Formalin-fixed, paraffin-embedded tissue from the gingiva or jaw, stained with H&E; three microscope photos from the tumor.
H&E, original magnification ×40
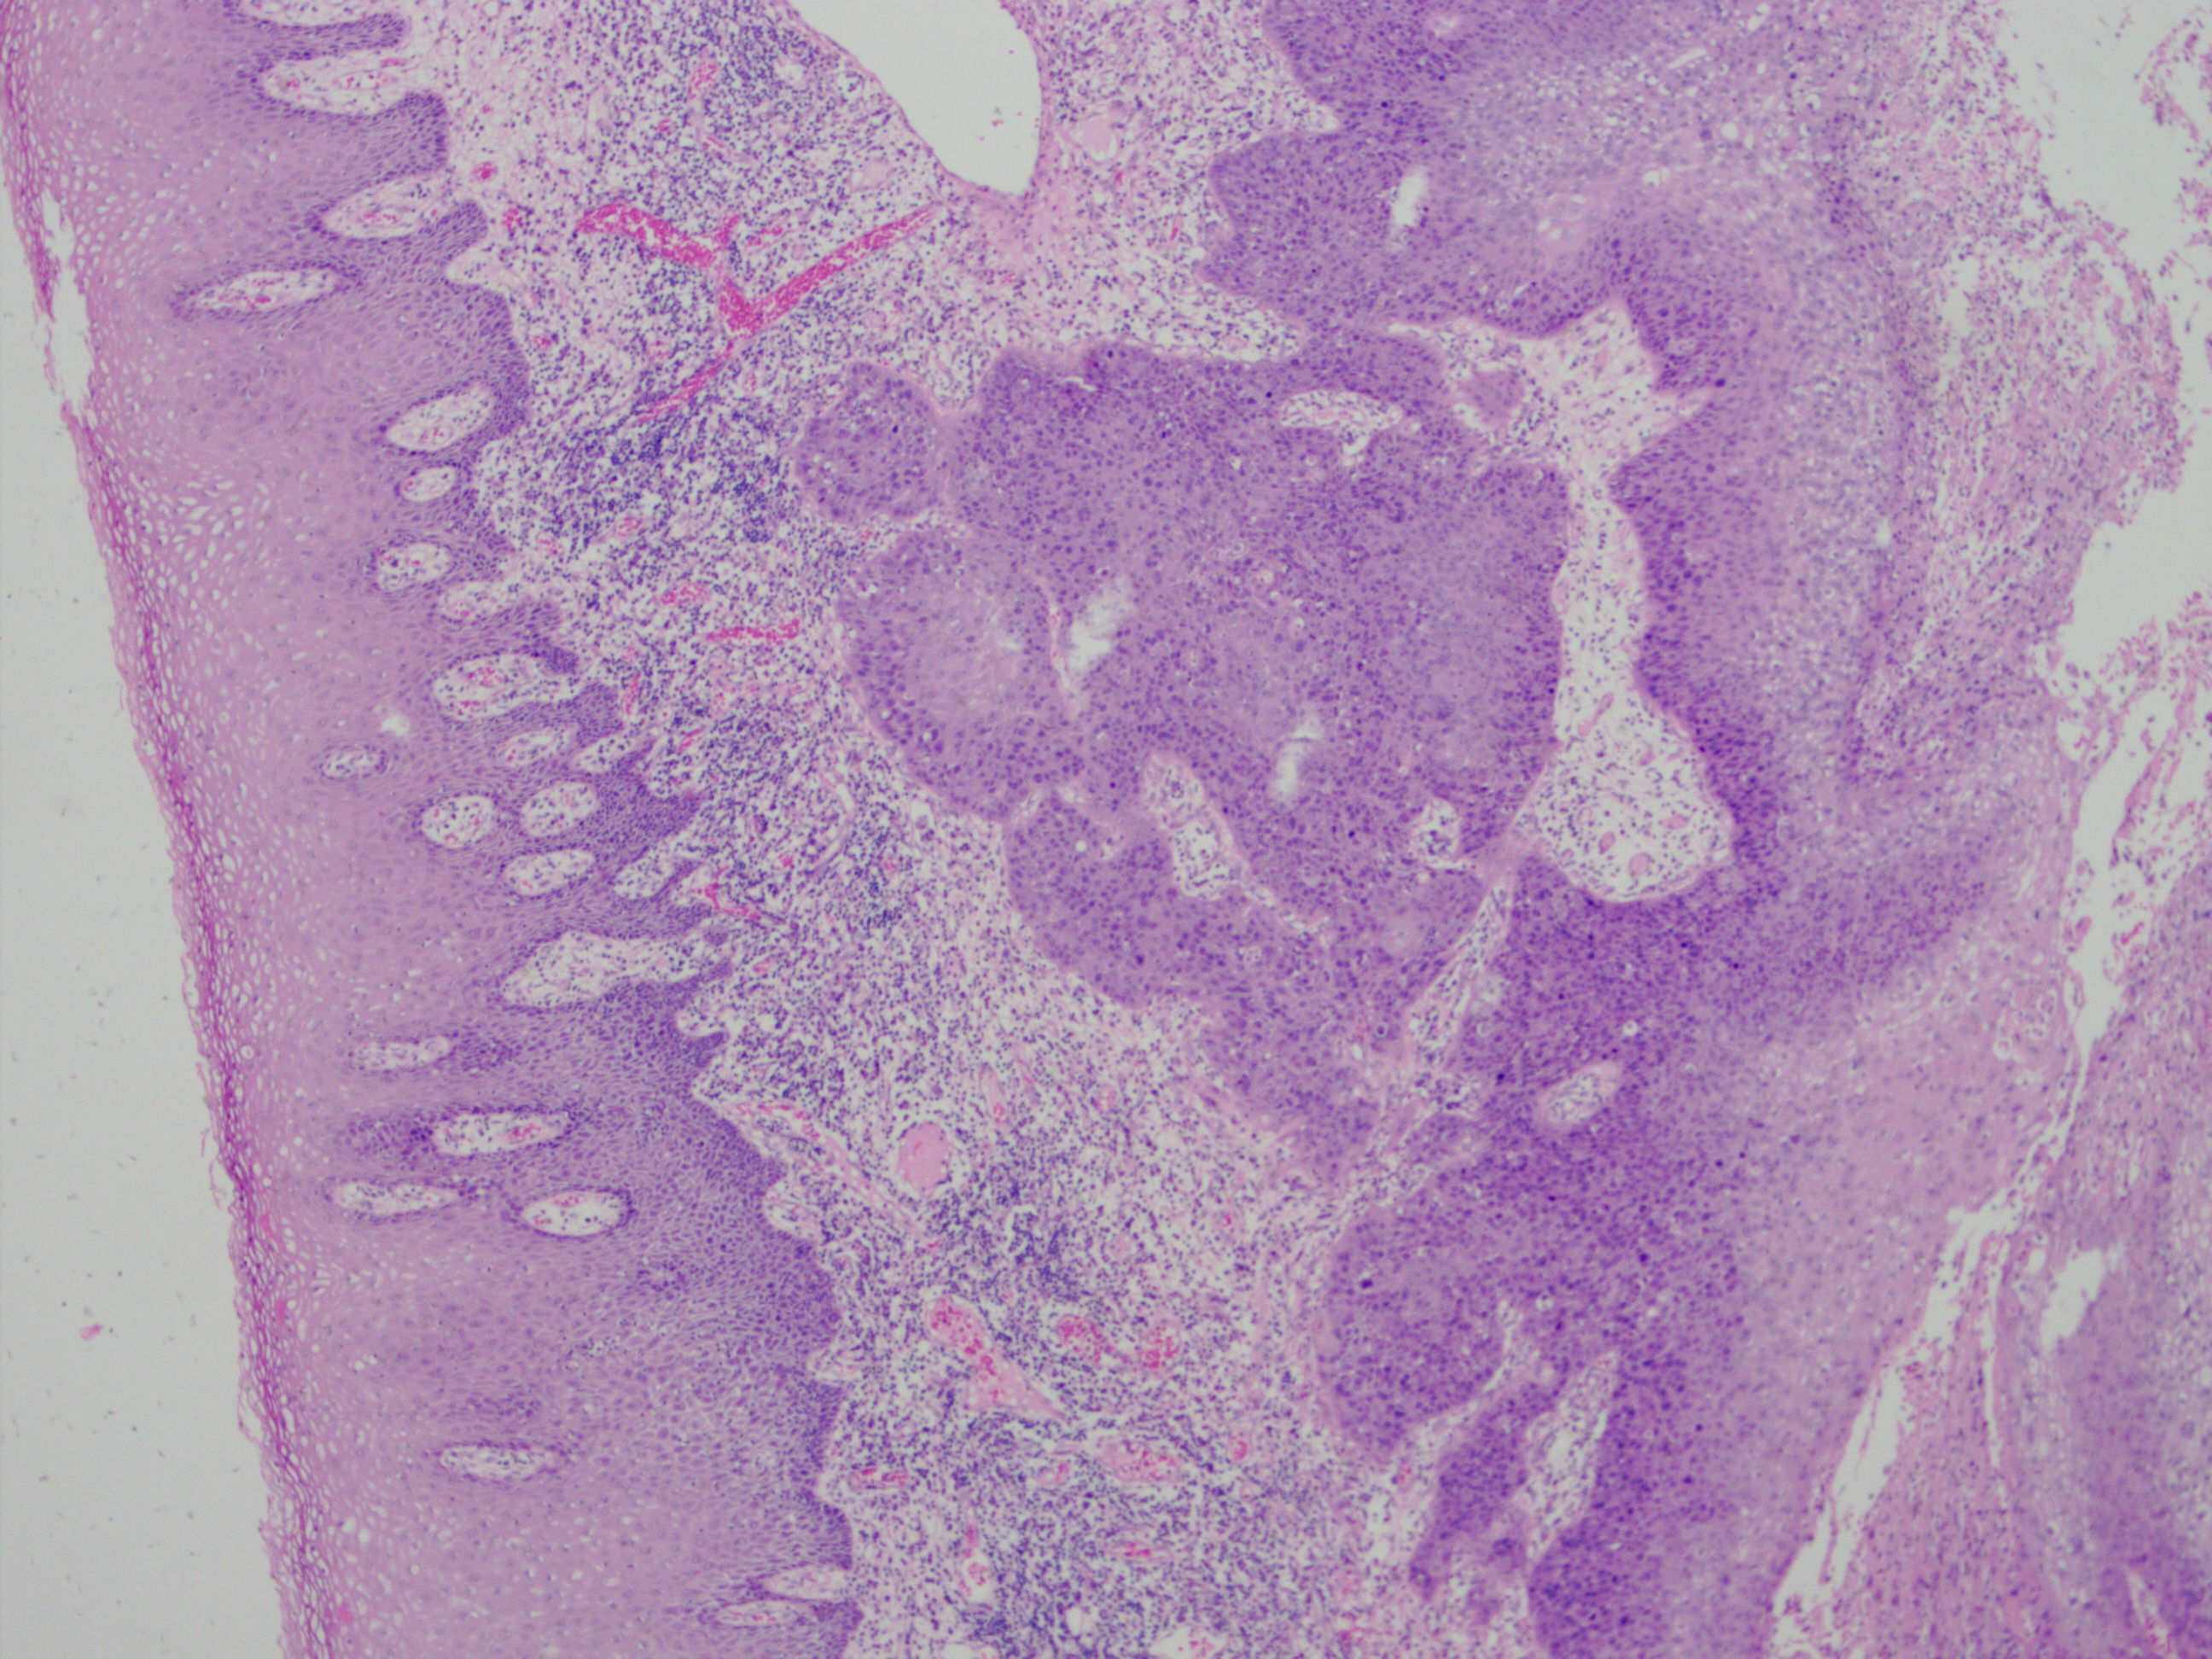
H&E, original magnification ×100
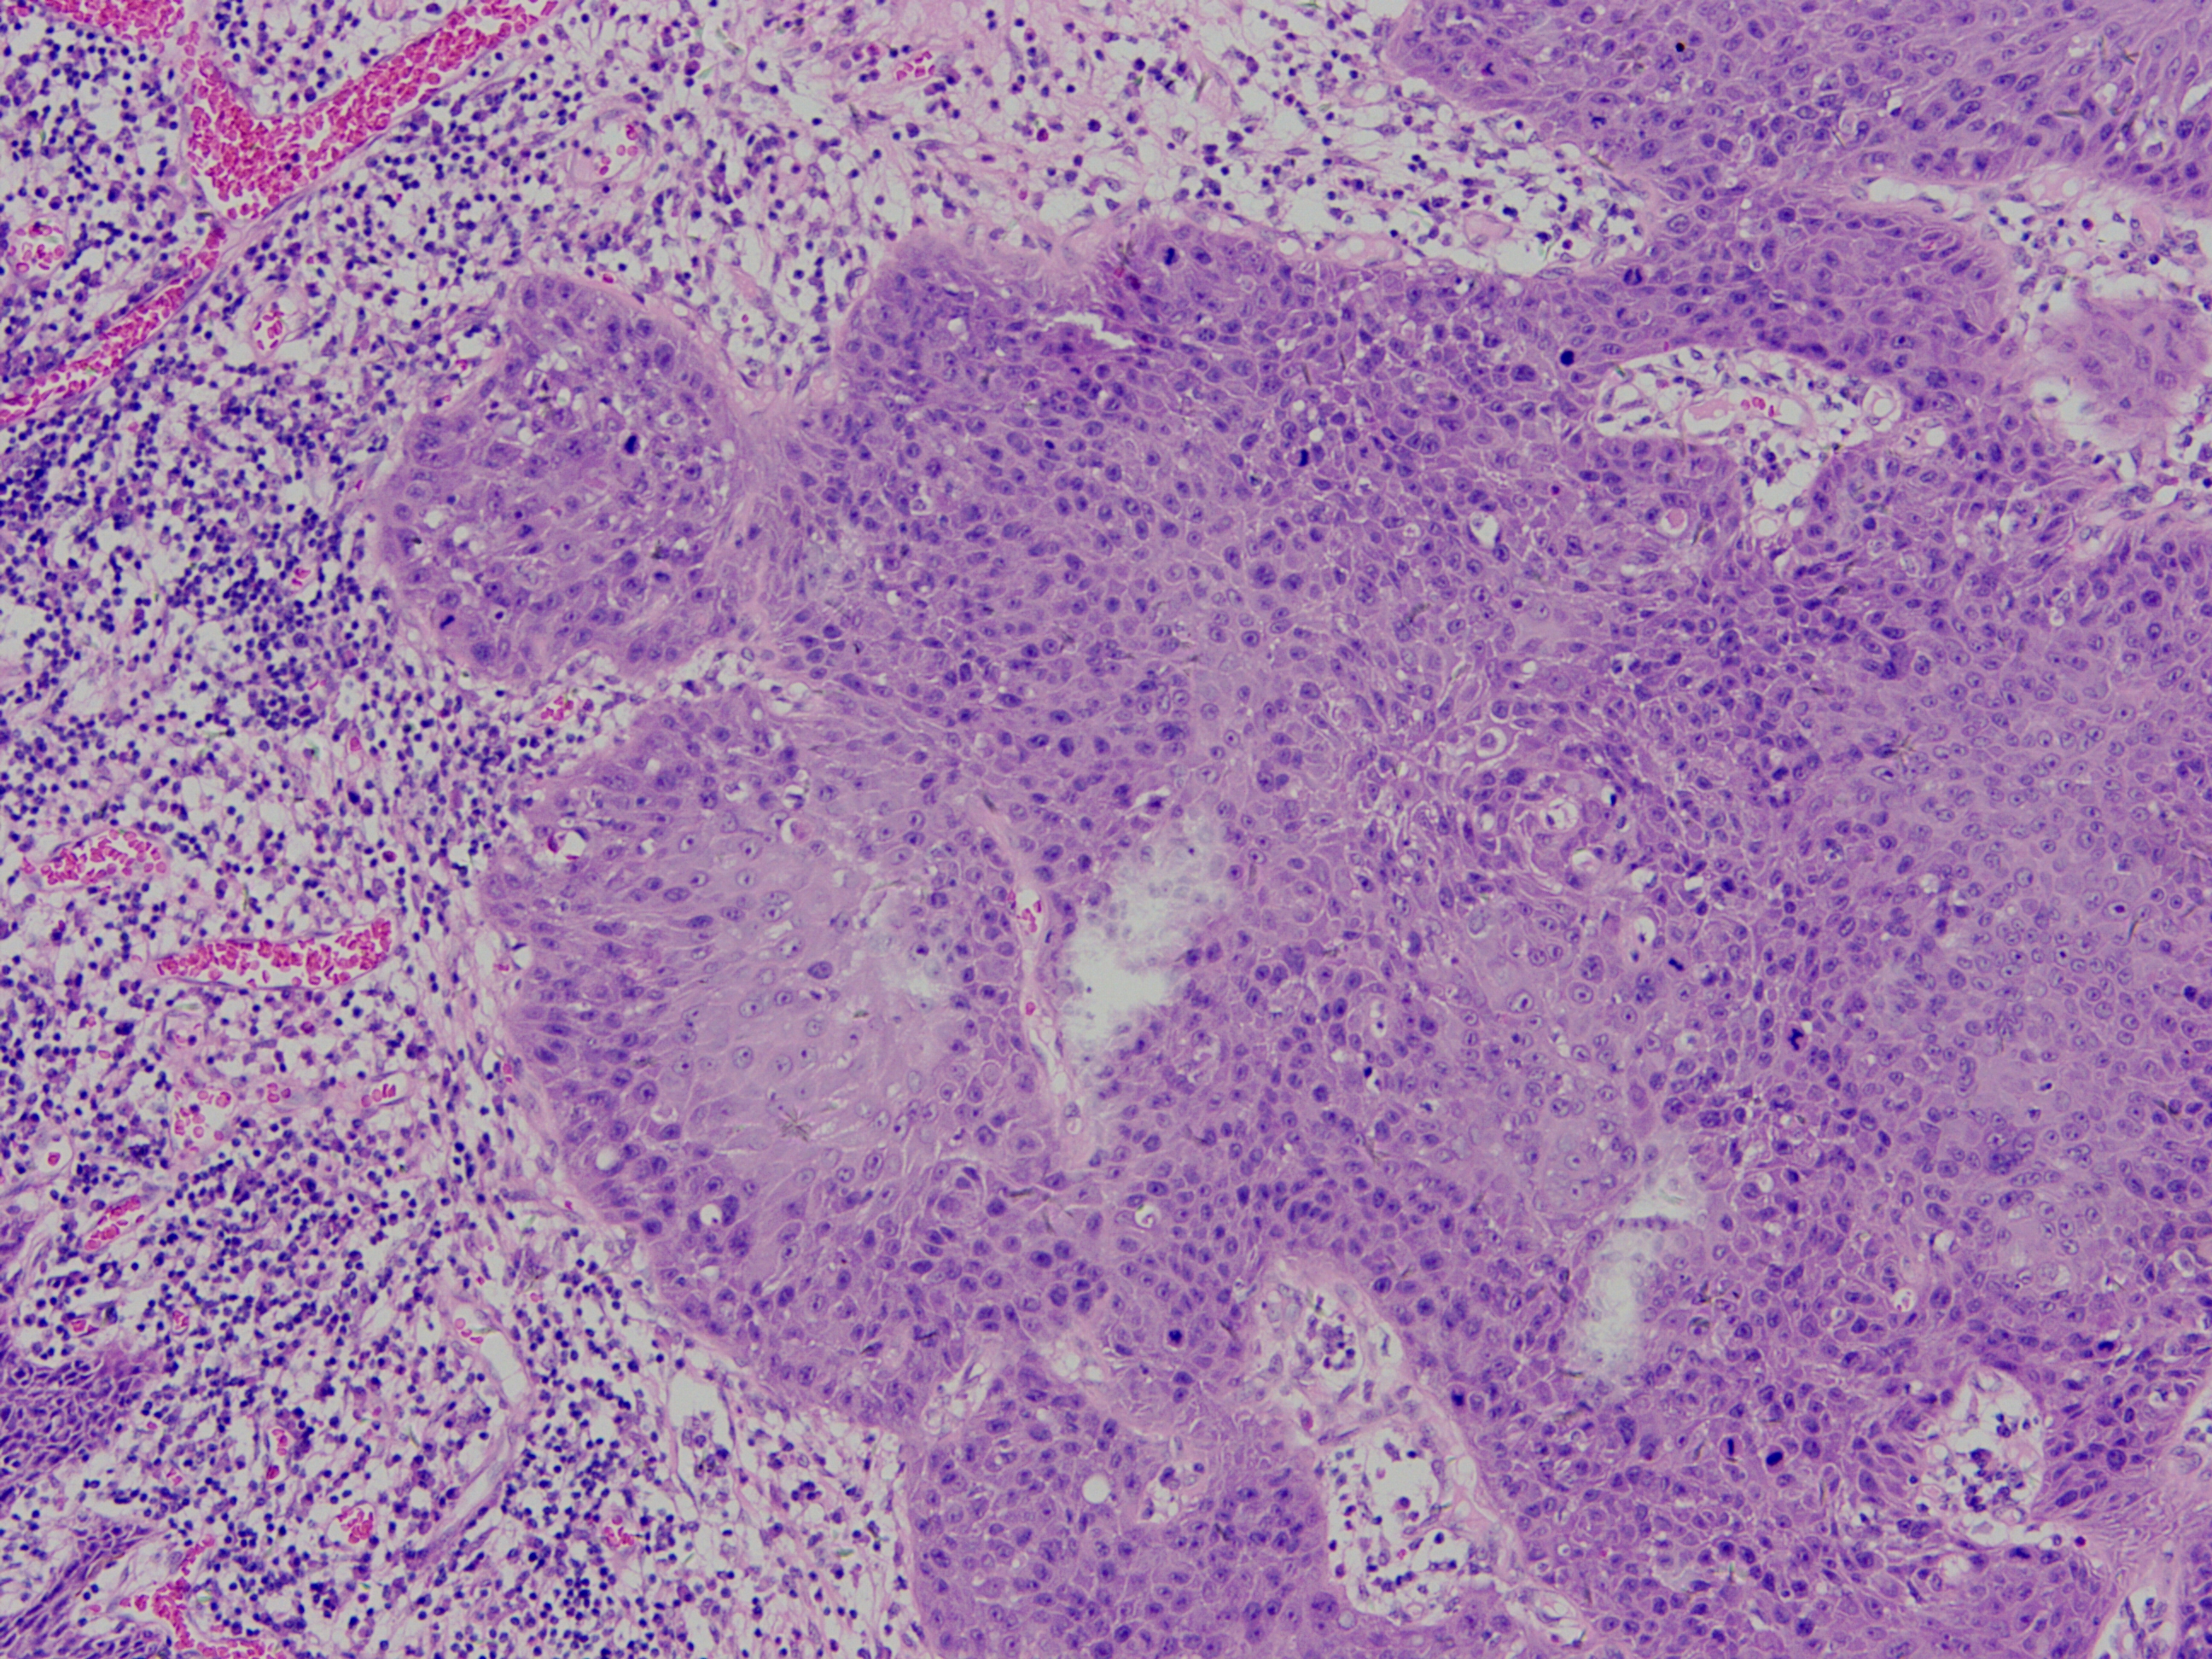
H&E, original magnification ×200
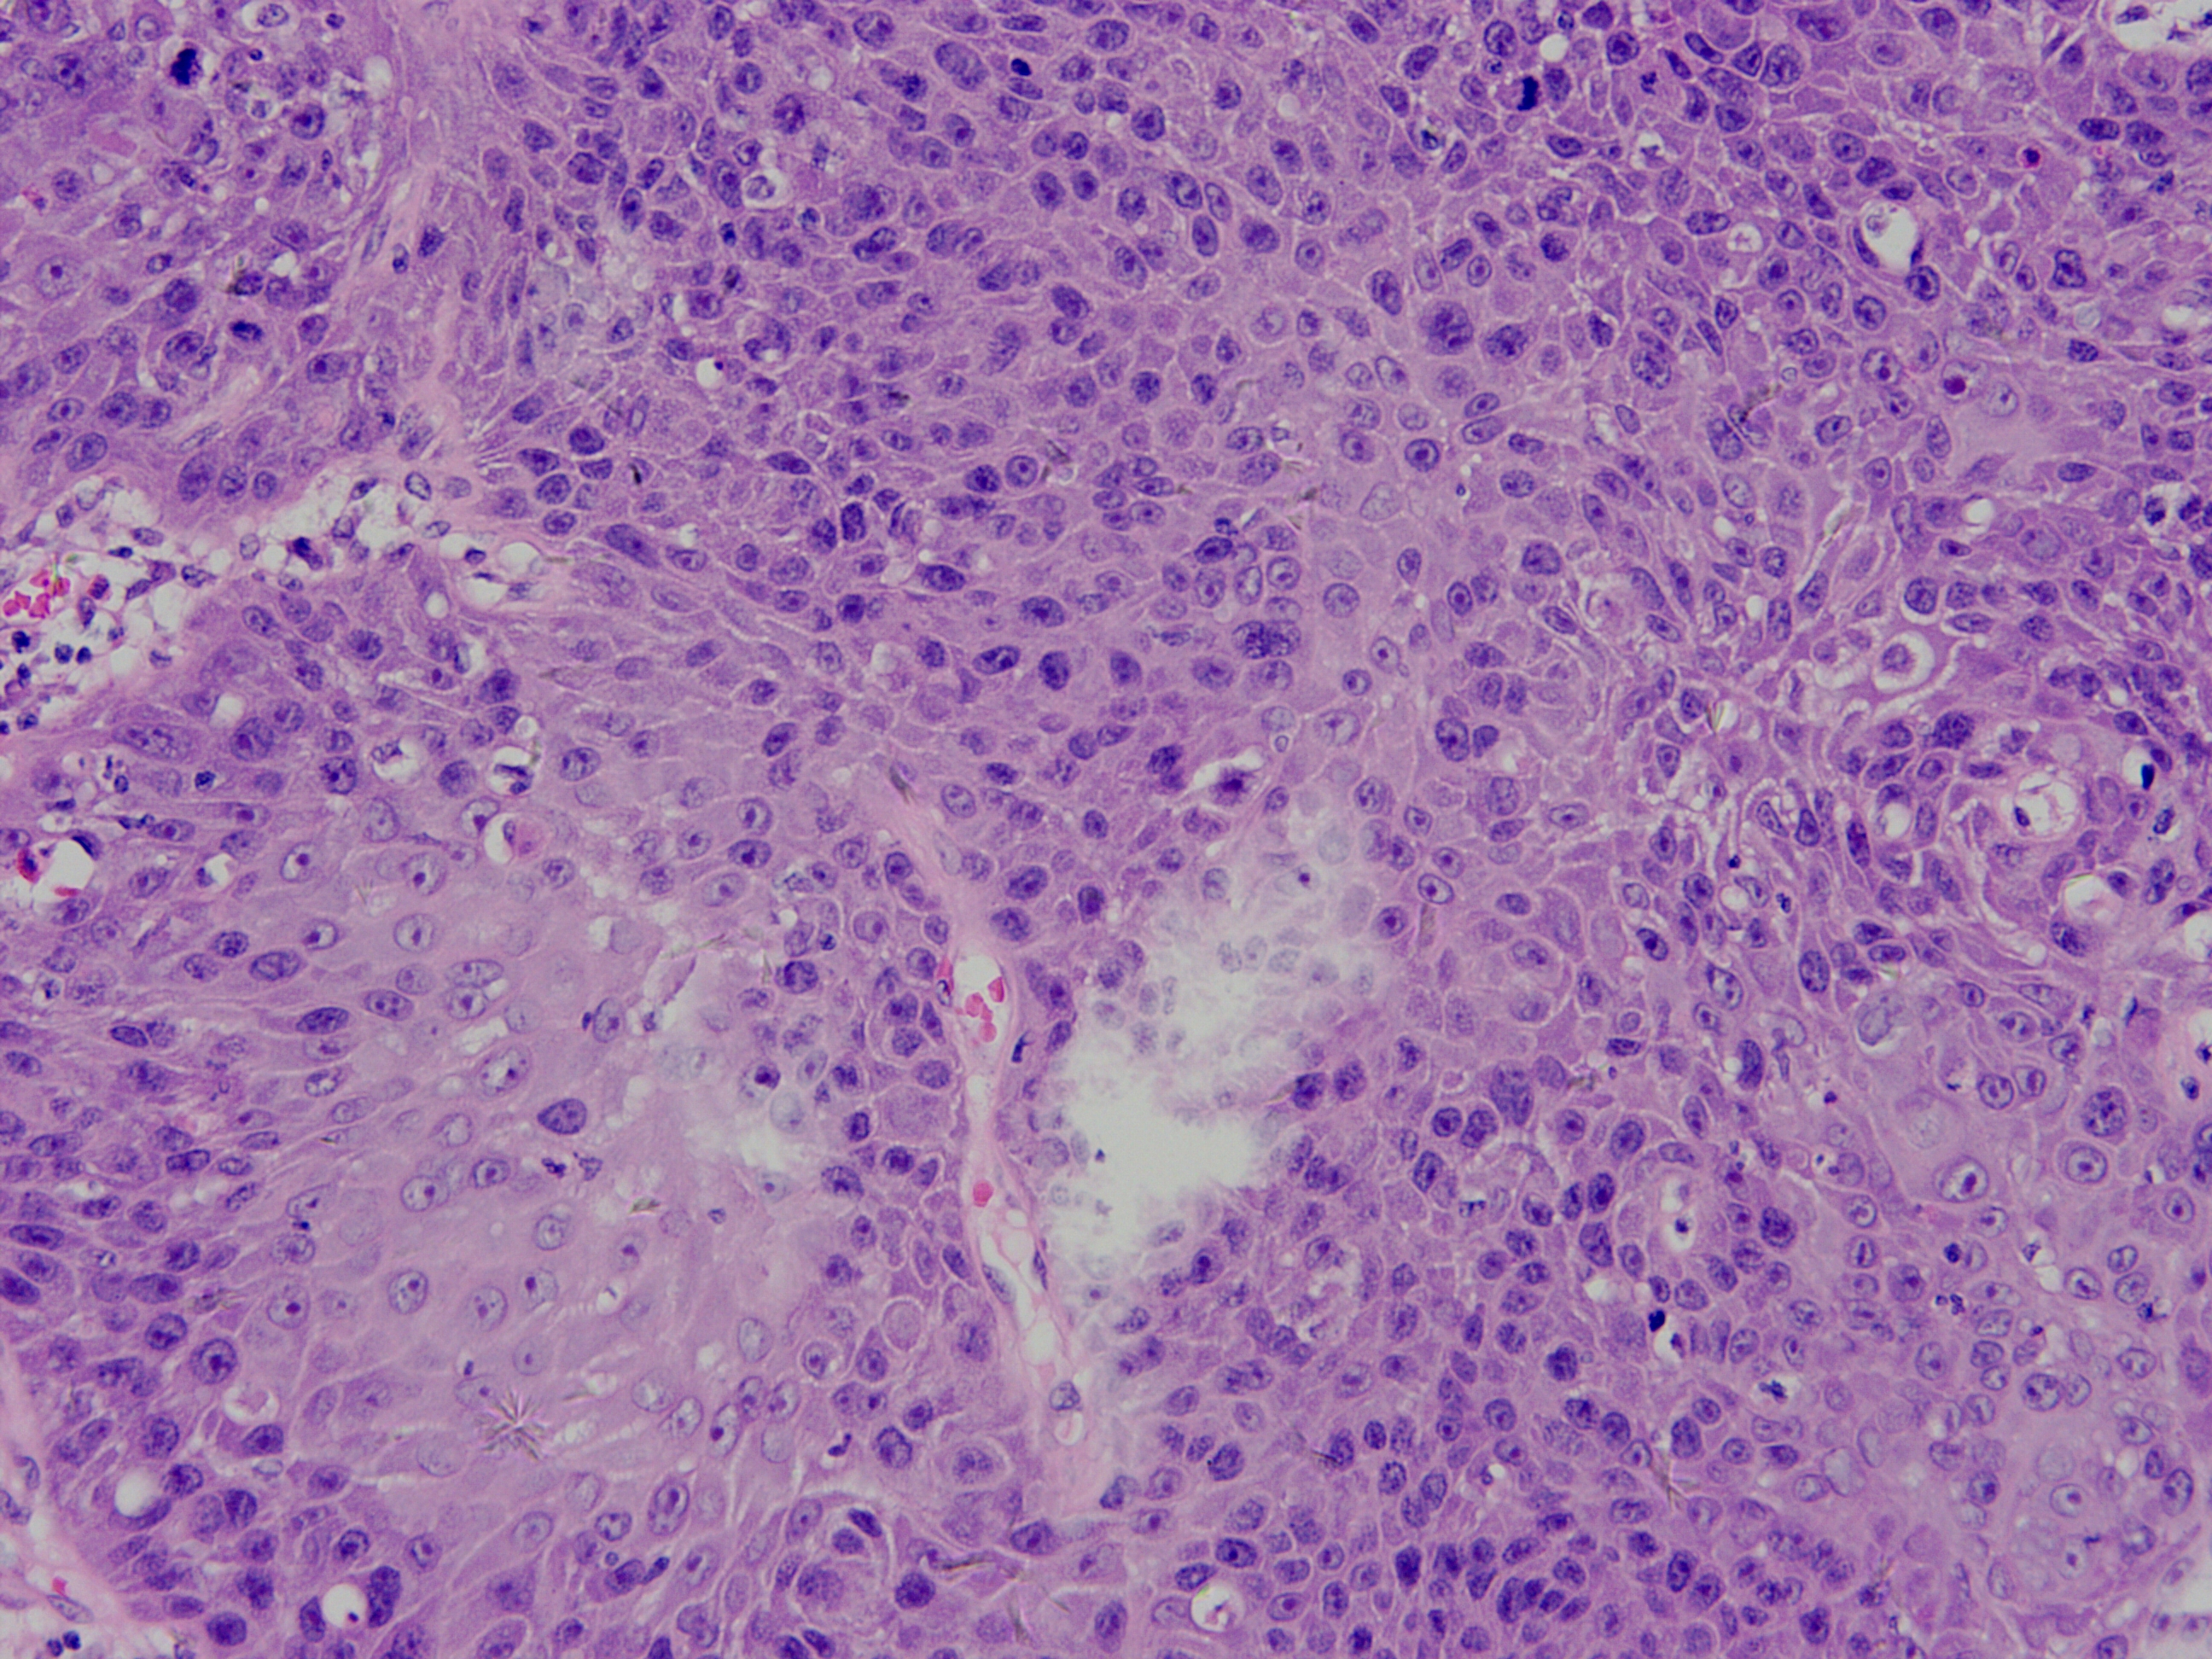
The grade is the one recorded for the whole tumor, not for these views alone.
The recorded diagnosis is squamous cell carcinoma (SCC), moderately differentiated.